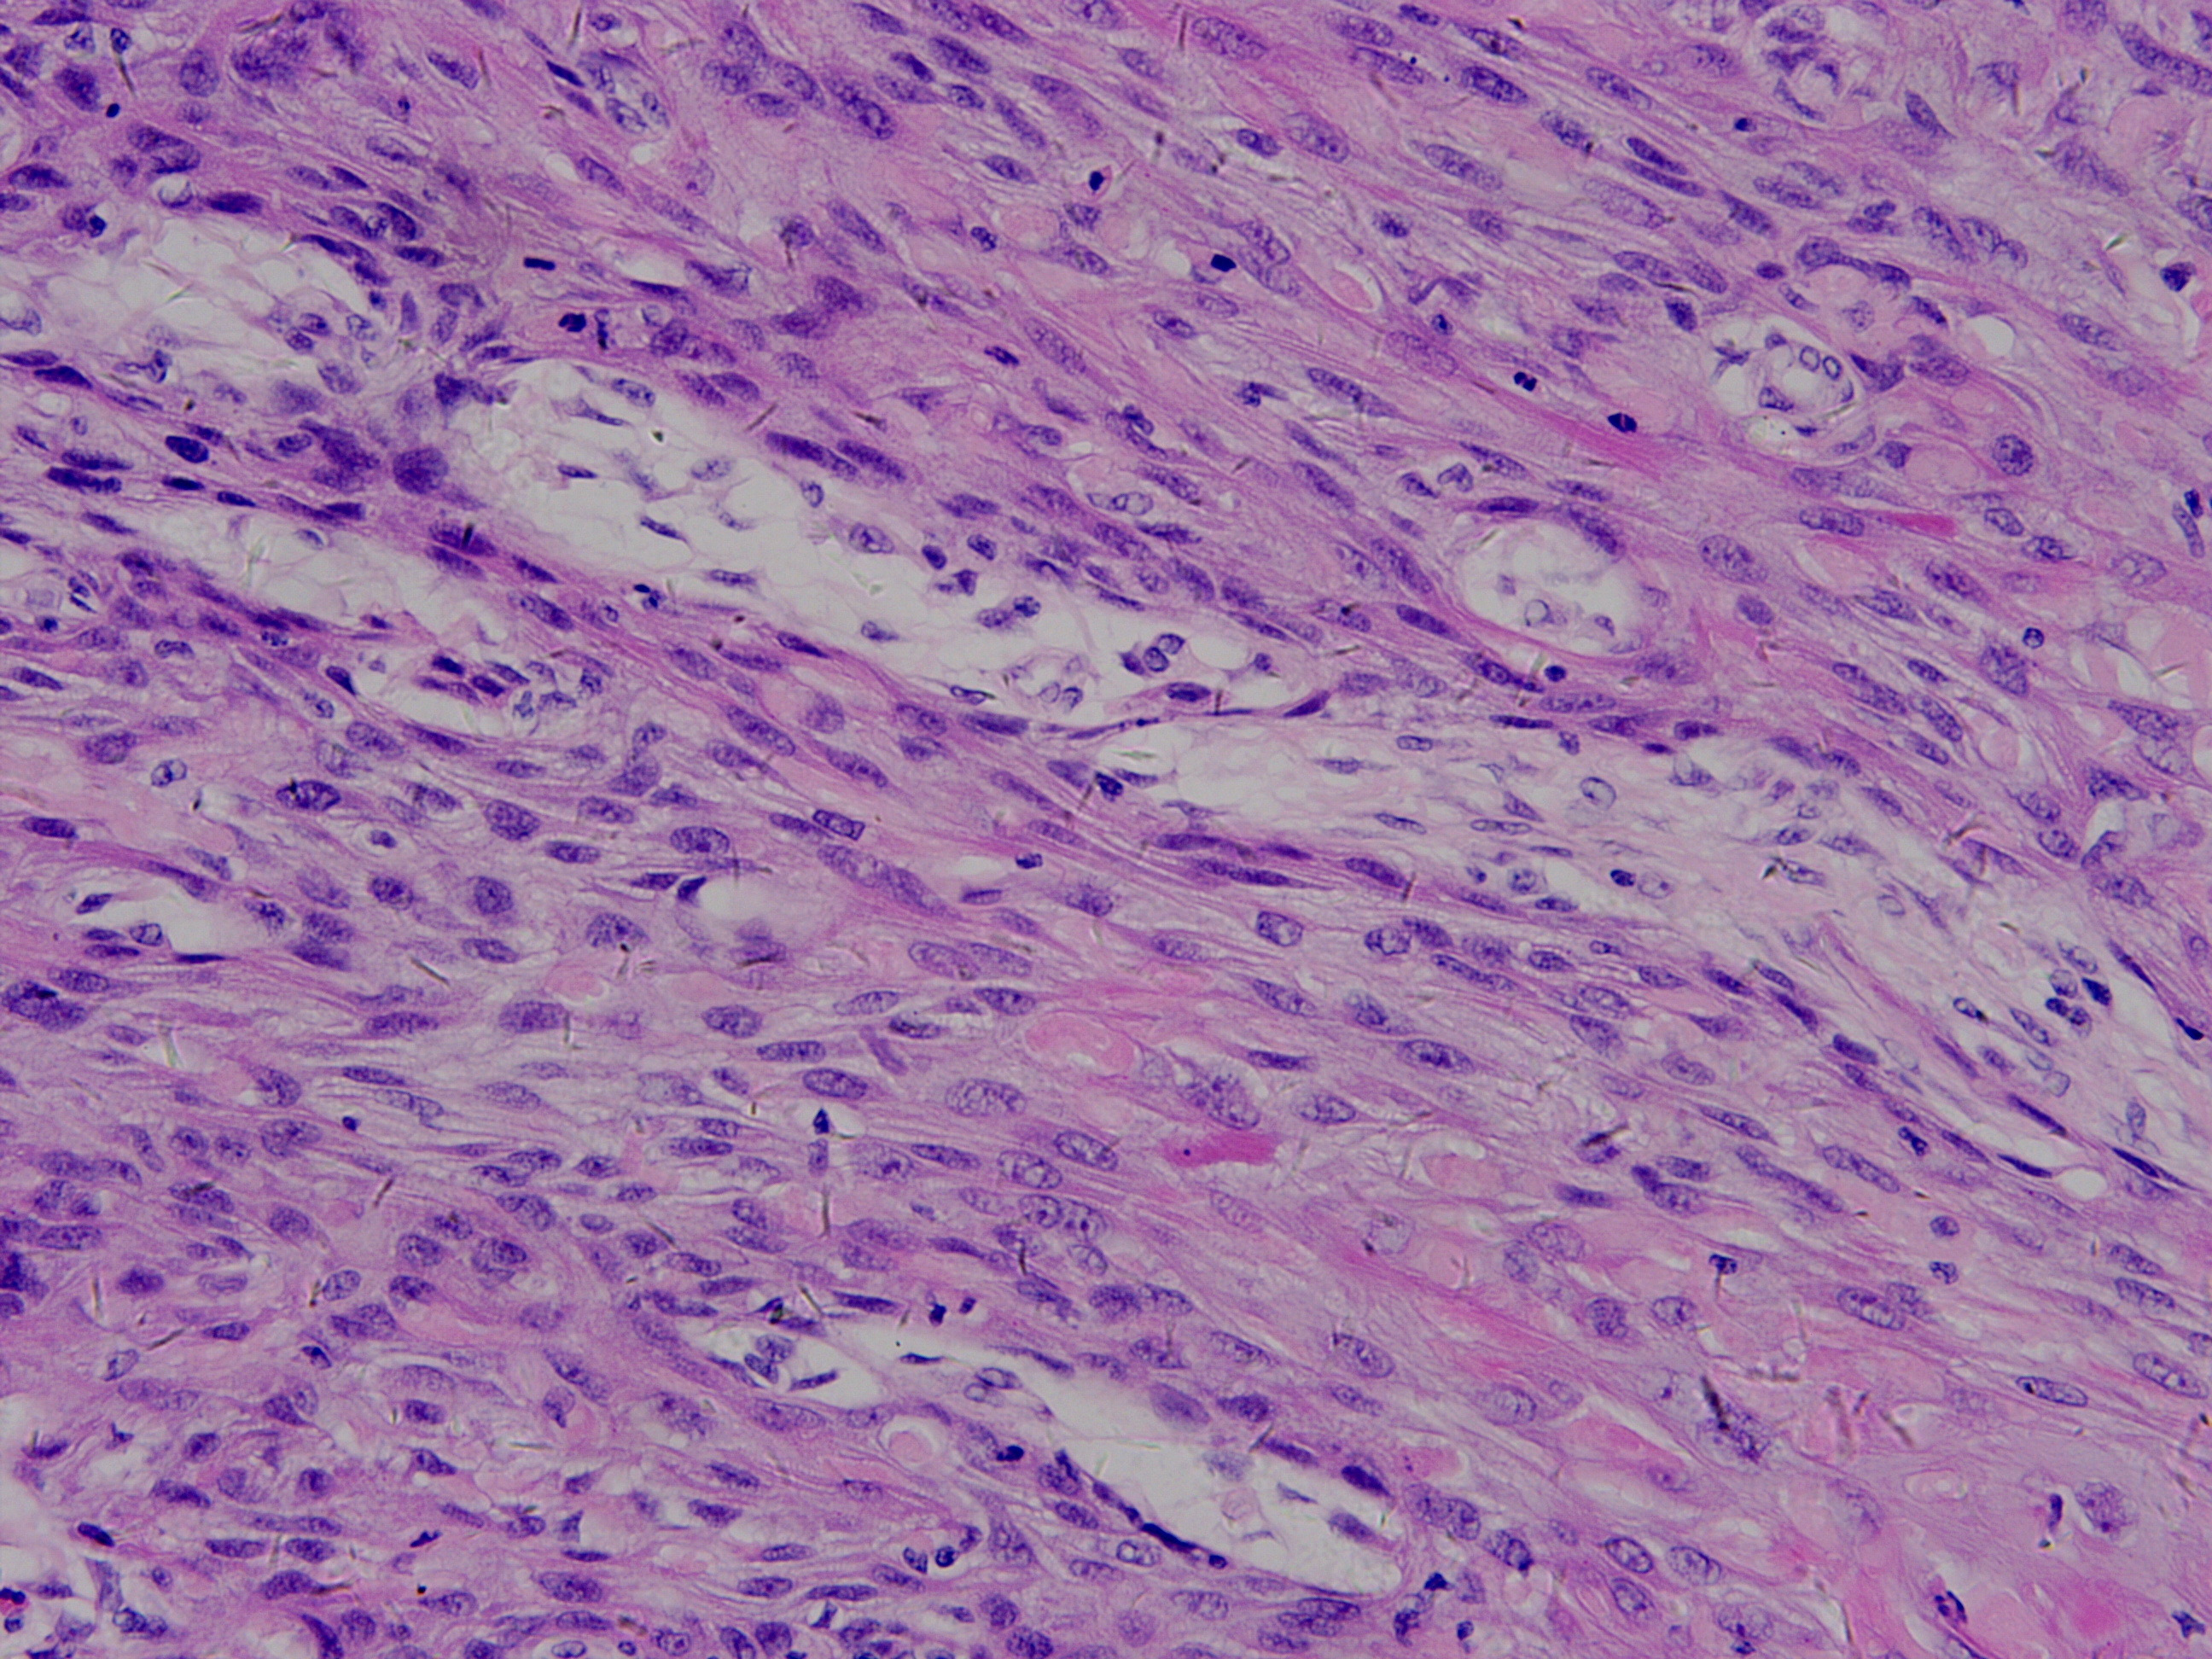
Above: 20x objective.
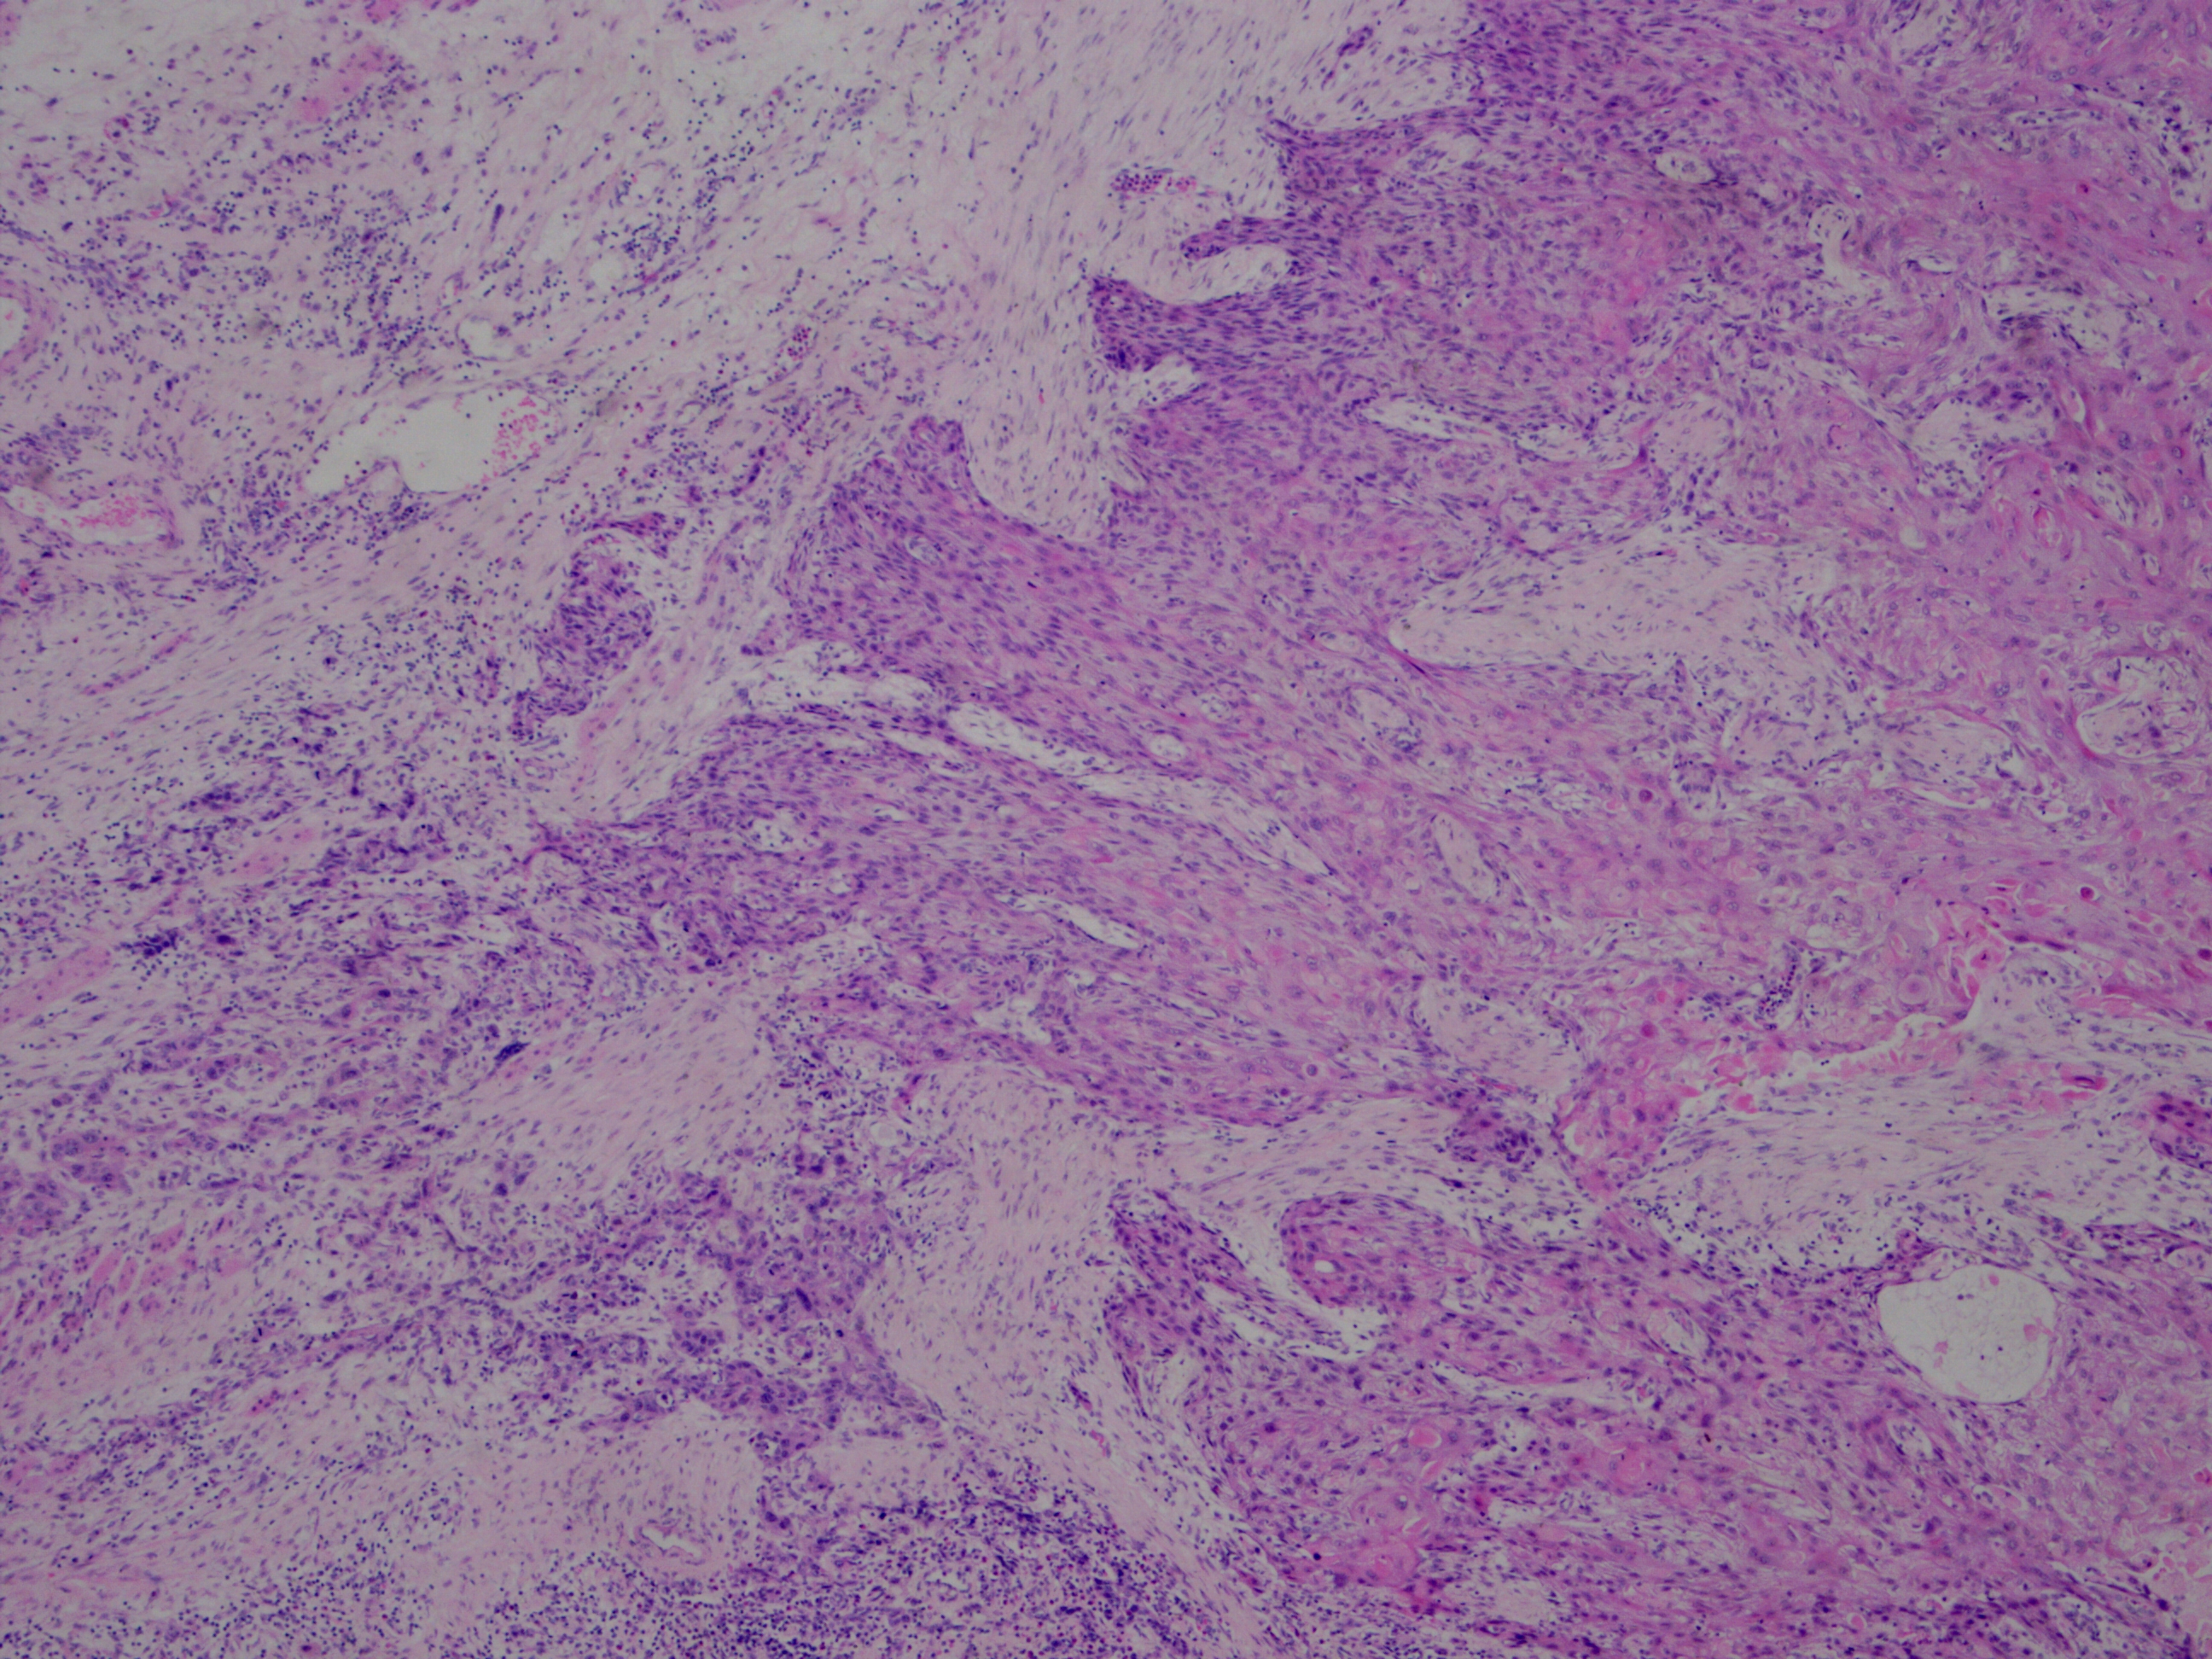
Above: 4x objective.
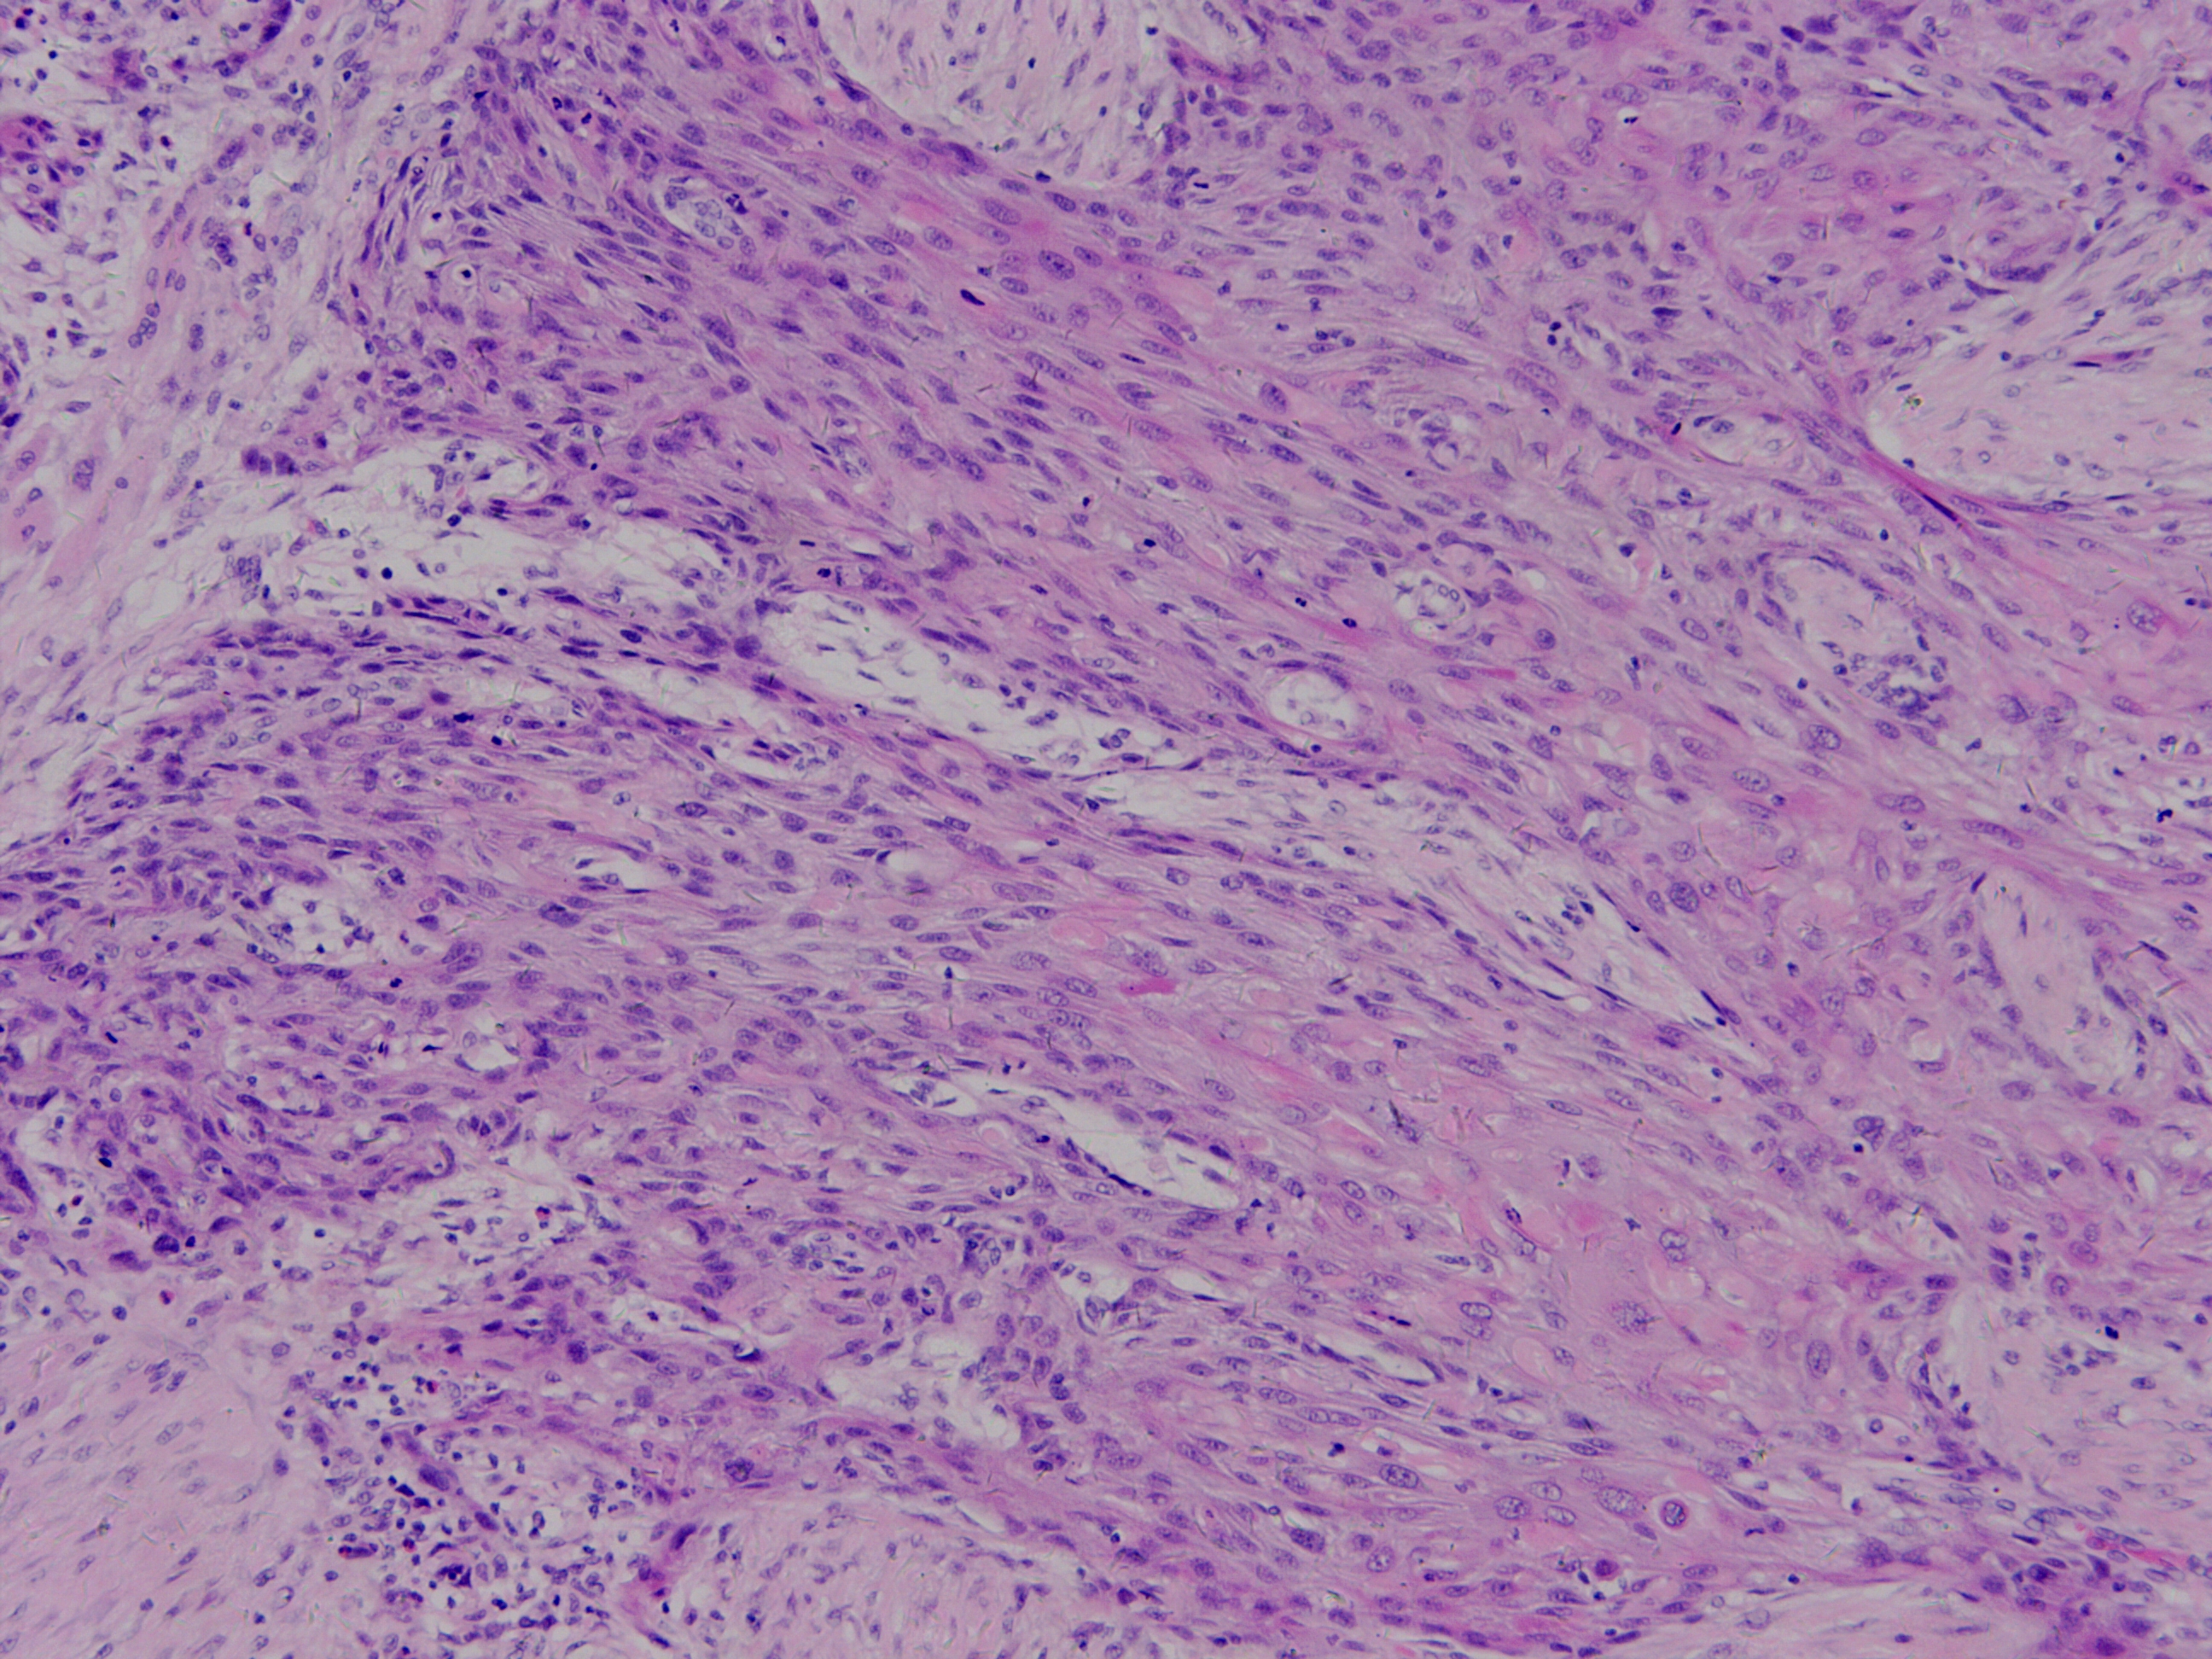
Above: 10x objective.
Light microscopy, hematoxylin and eosin stain, tissue from the oropharynx or palate. In view is the tumor core.
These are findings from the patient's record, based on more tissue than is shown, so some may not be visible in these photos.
Diagnosis: squamous cell carcinoma
Histologic grade: moderately differentiated
Perineural invasion (PNI): not recorded
Vascular invasion: not recorded
Metastasis to head and neck lymph nodes: recorded
Resection margin: clear of tumor